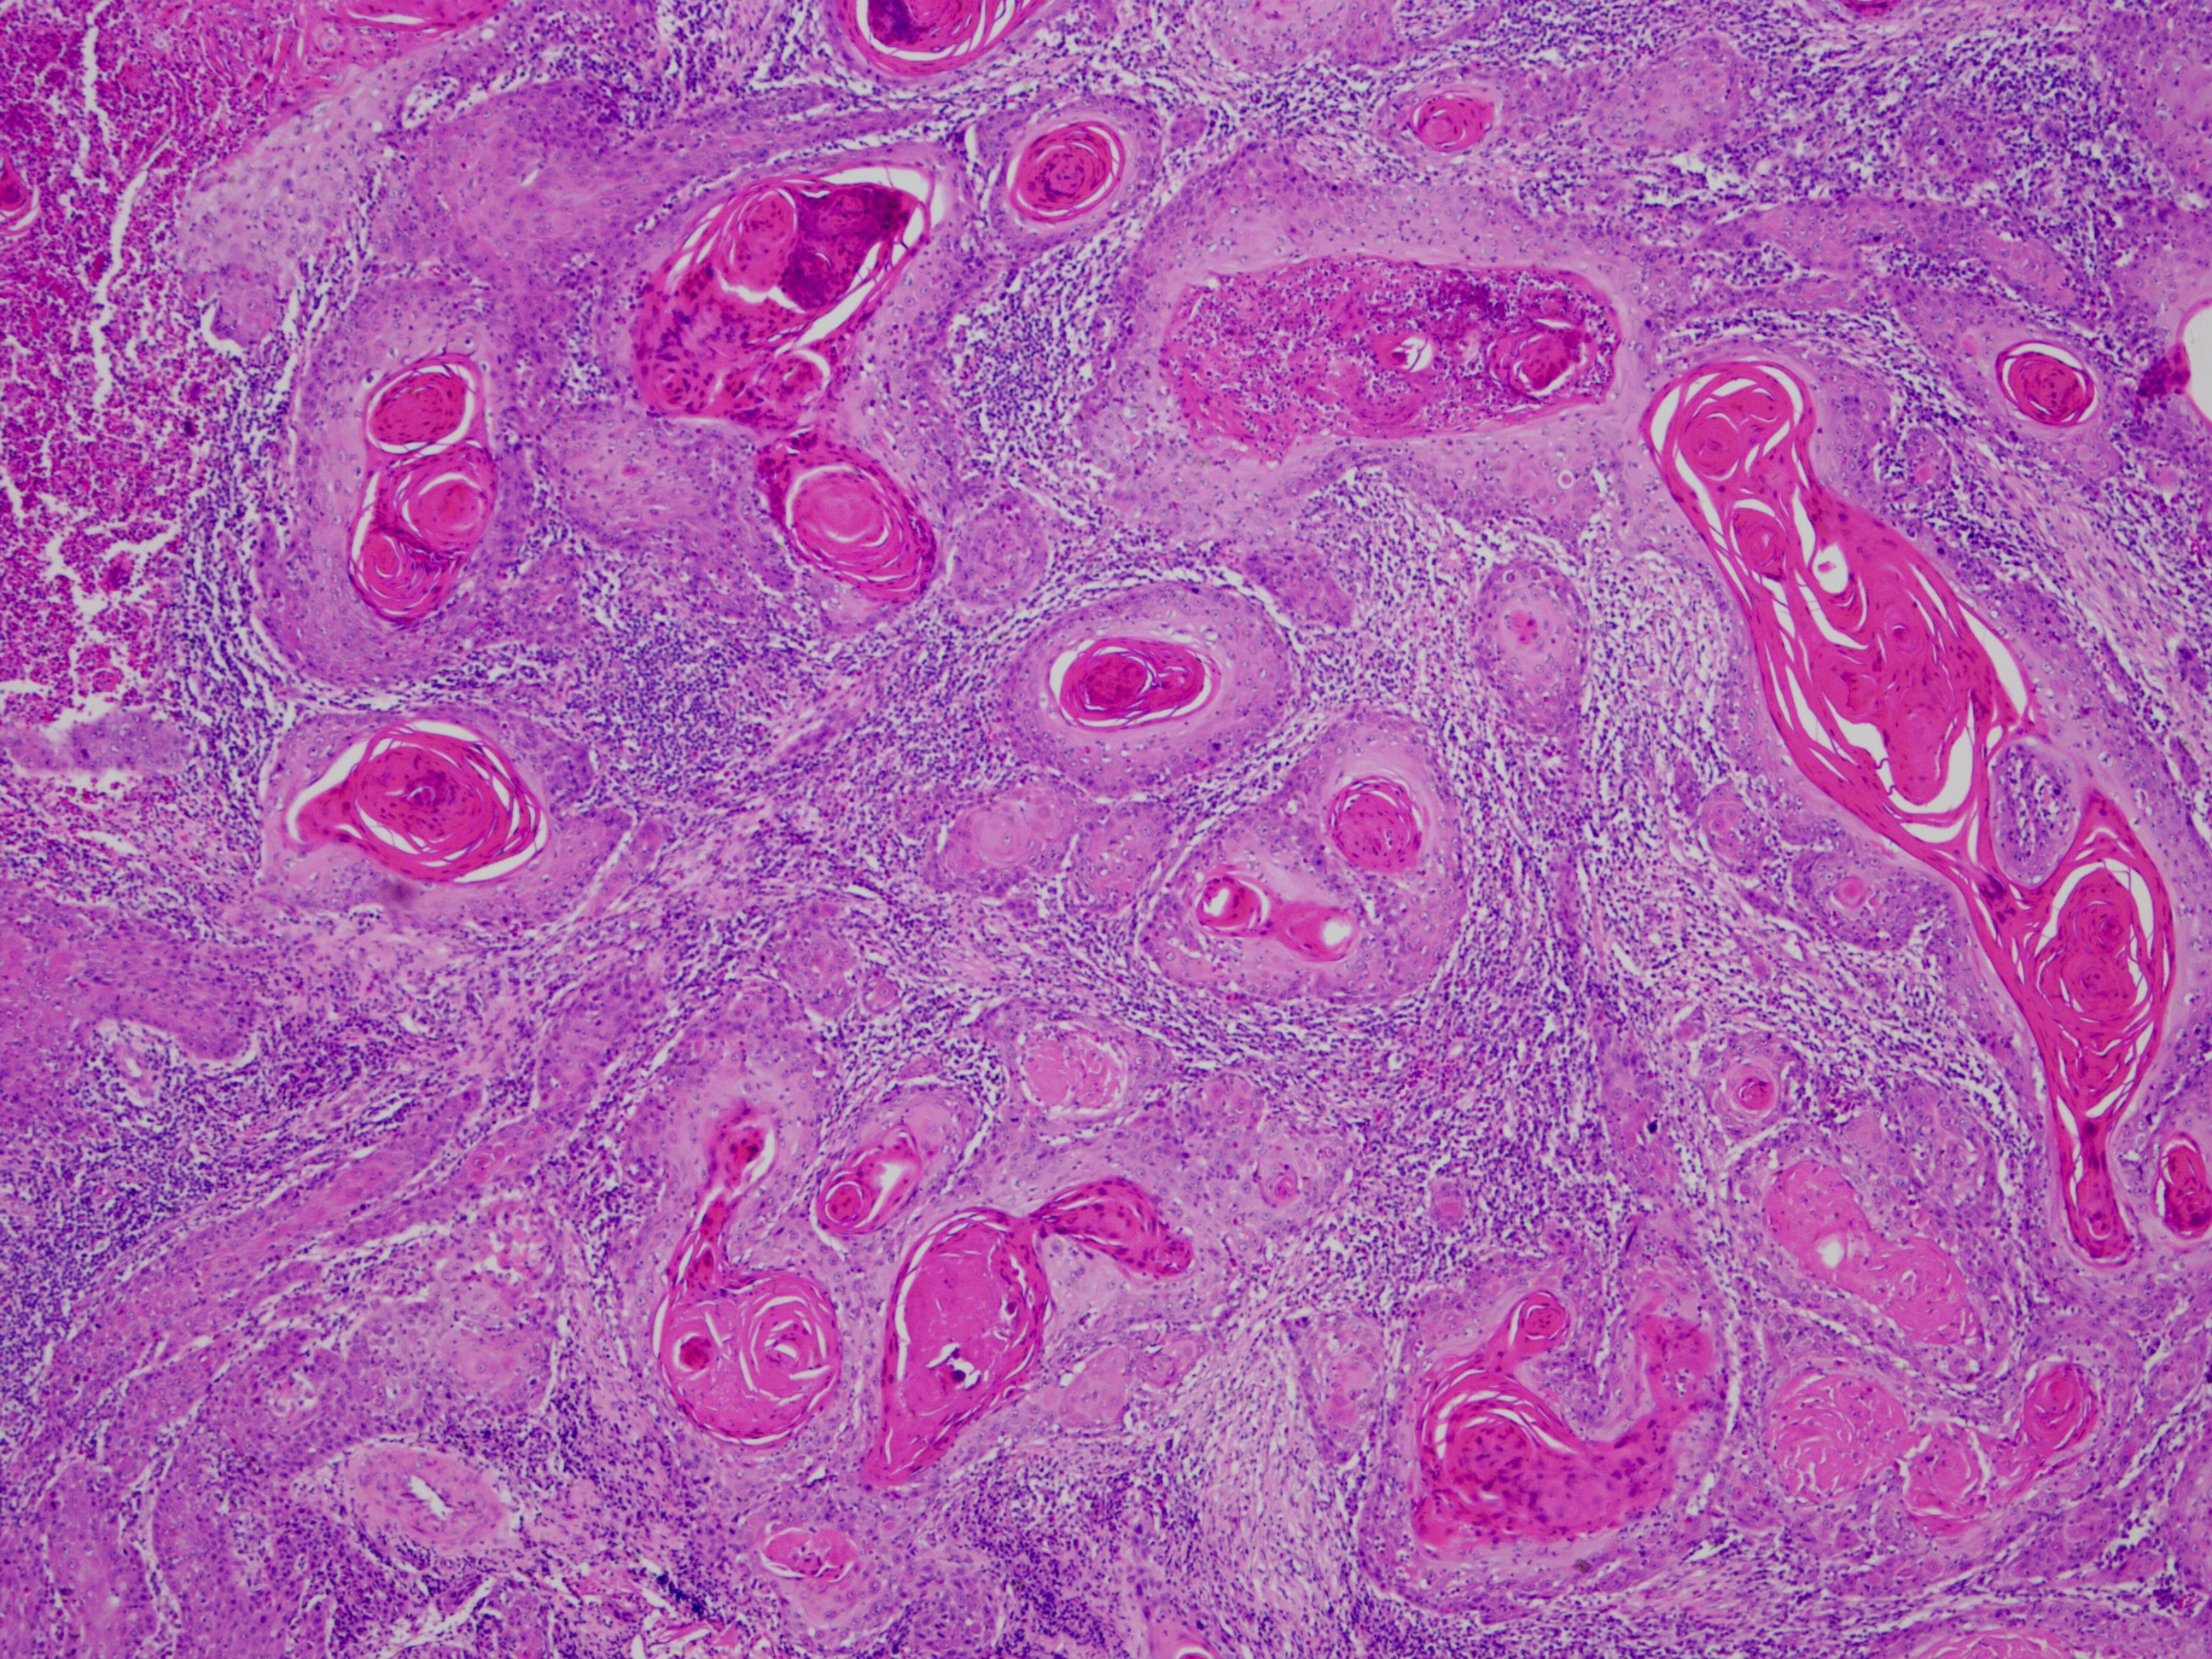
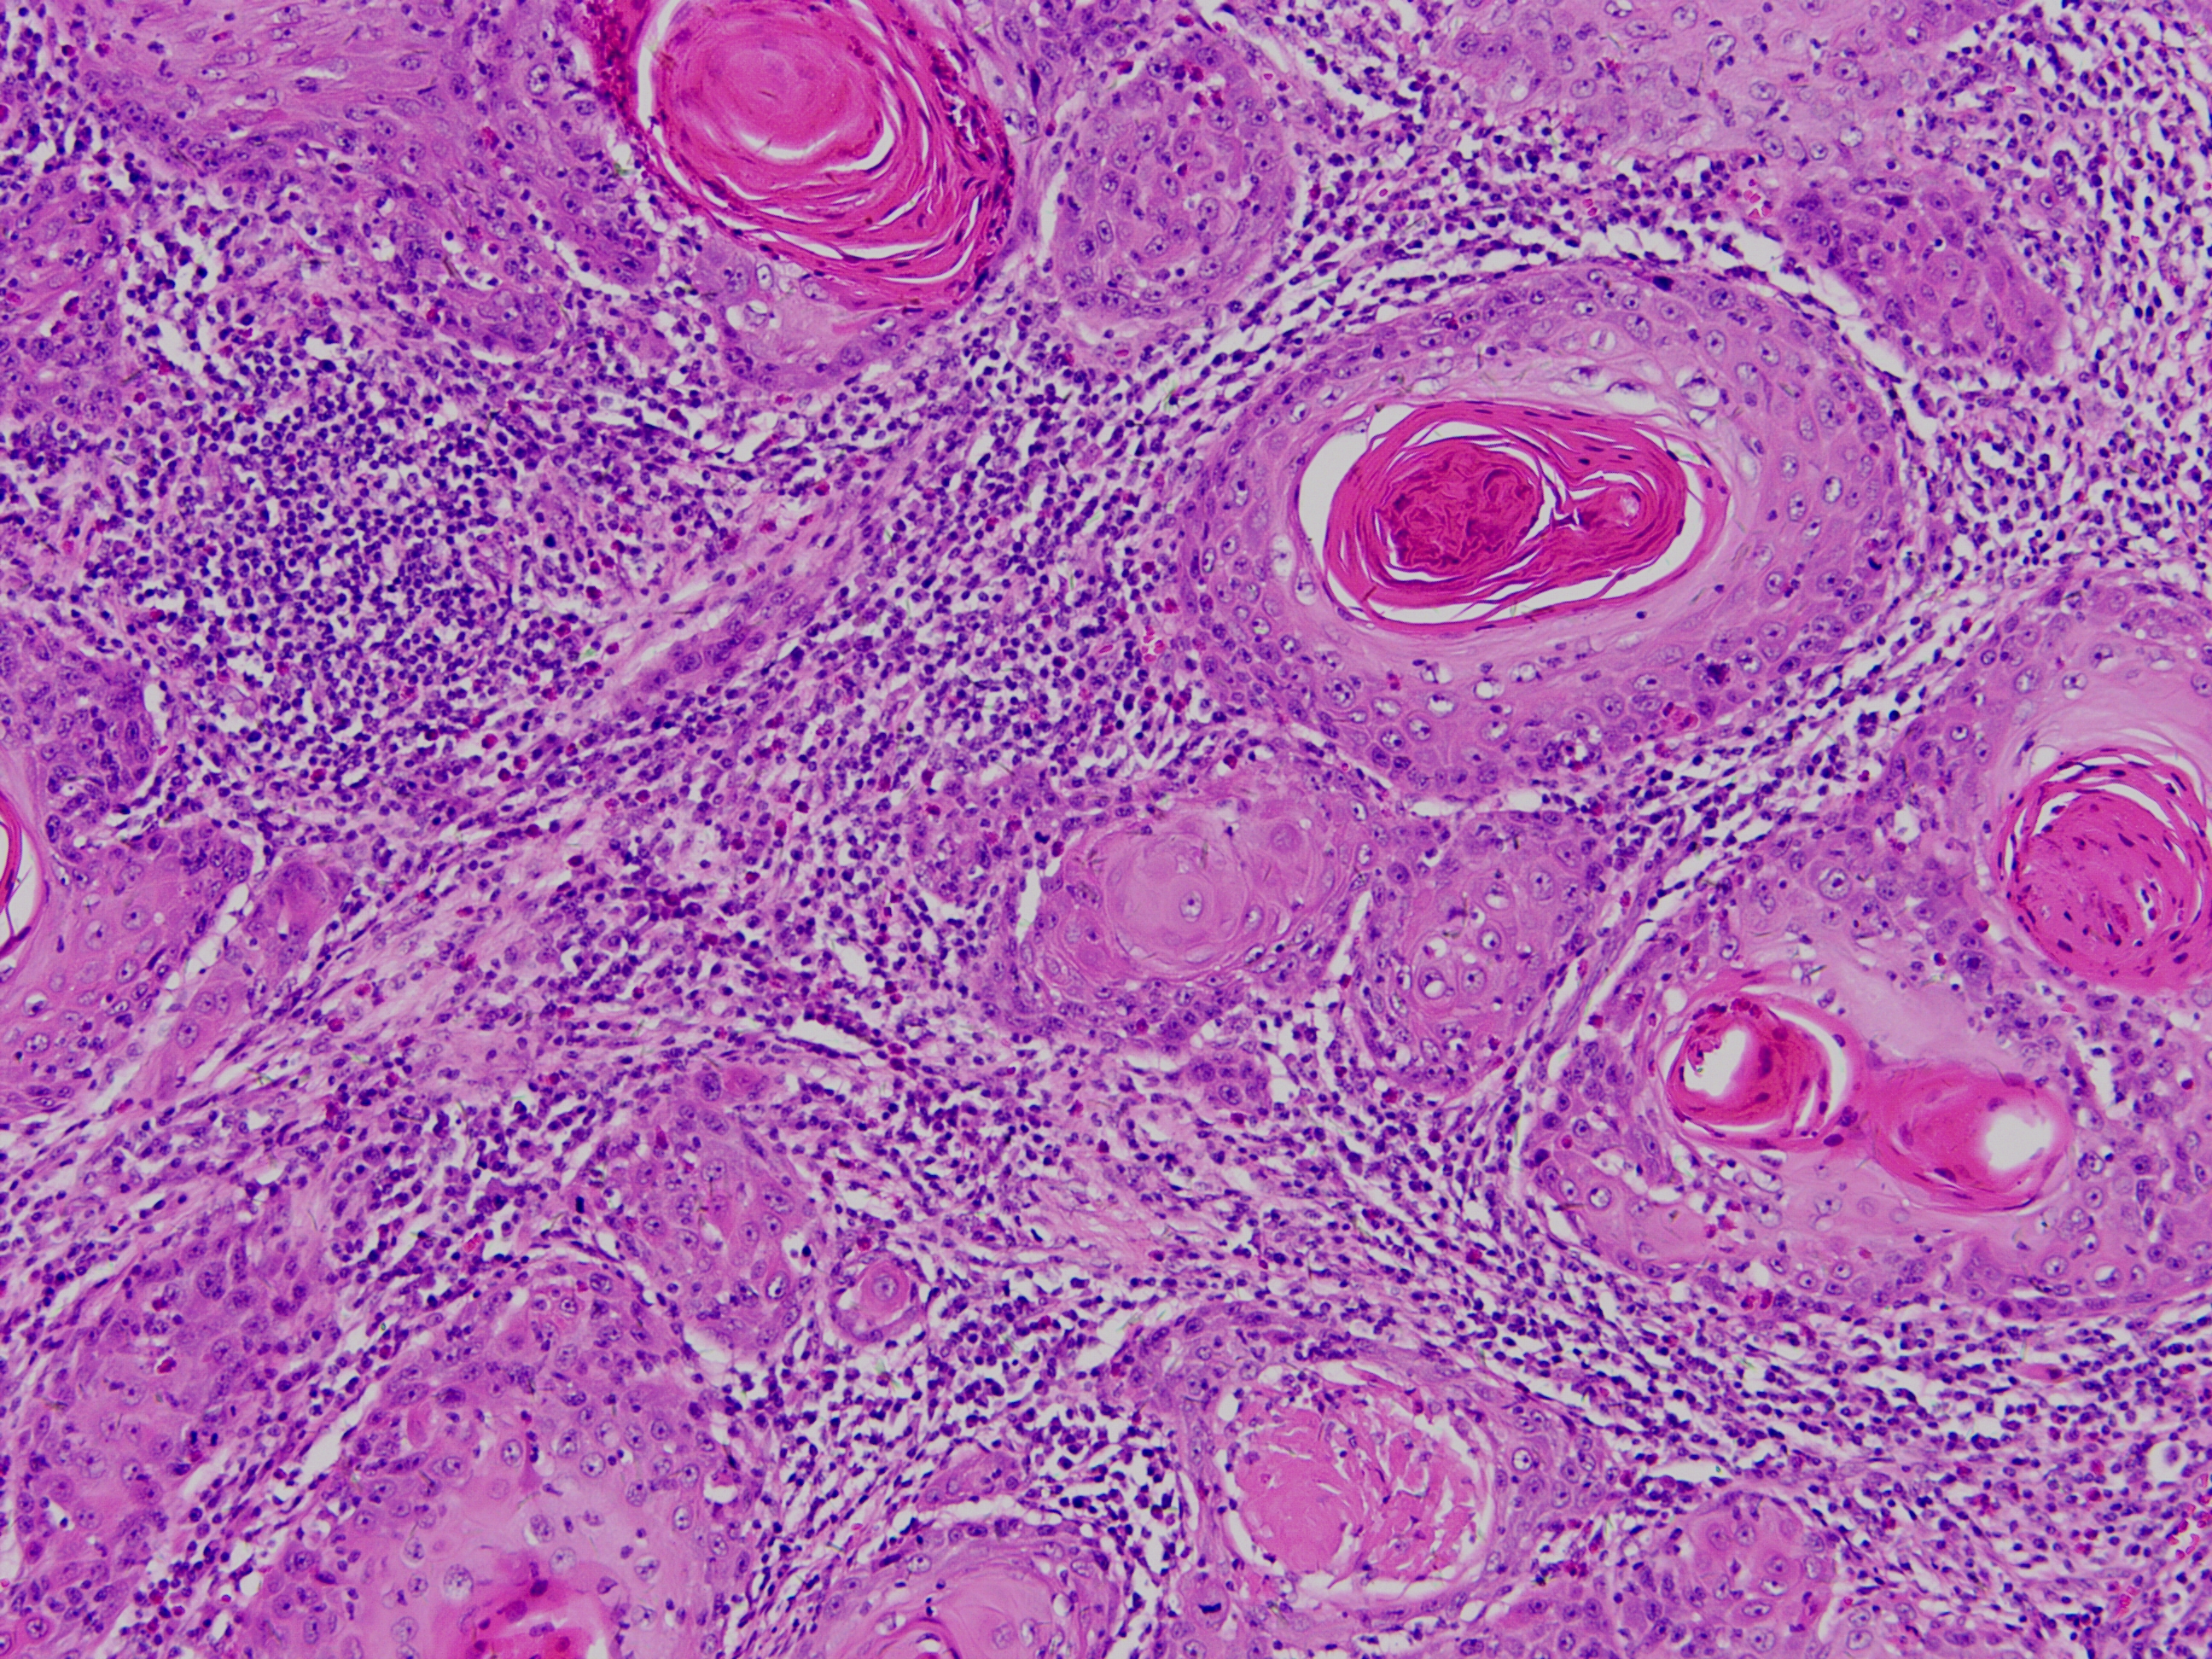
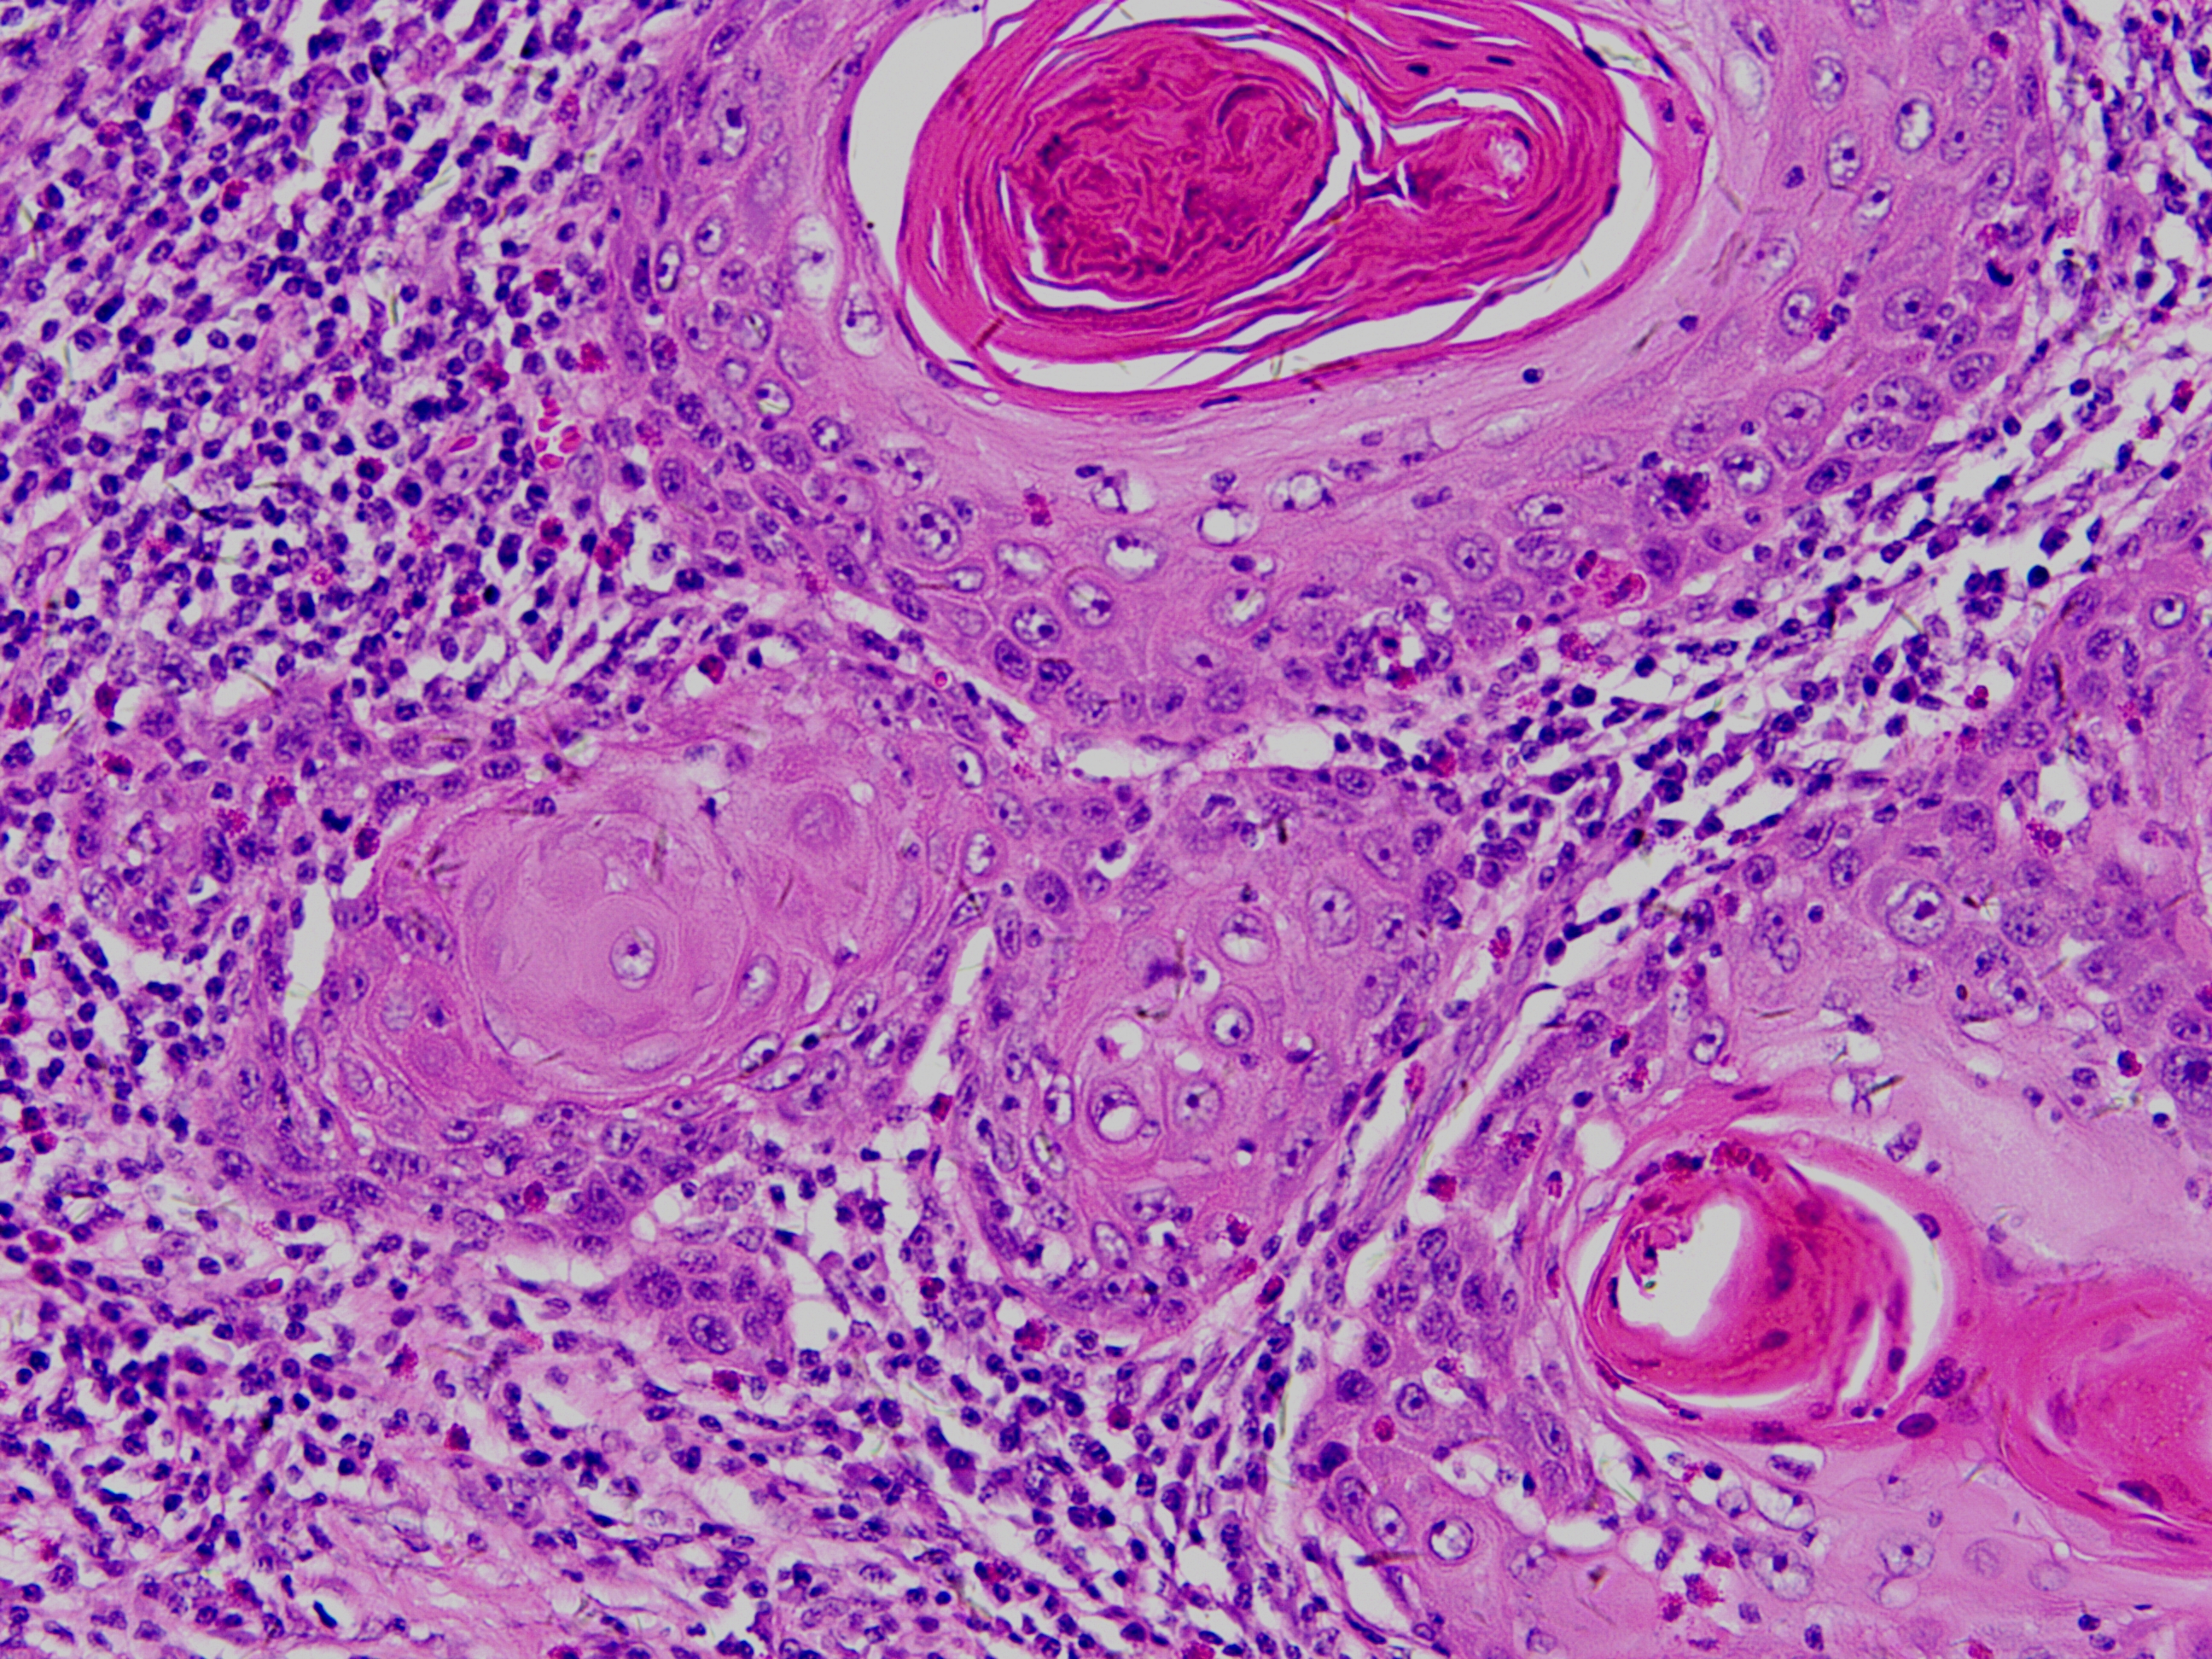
H&E section from the tongue showing the tumor core at ×40, ×100 and ×200, in that order.
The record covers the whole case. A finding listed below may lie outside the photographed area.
Diagnosis: squamous cell carcinoma
Tumor differentiation: well differentiated
Perineural invasion: noted
Vascular invasion: not noted
Regional lymph node metastasis: noted
Resection margin: clear of tumor